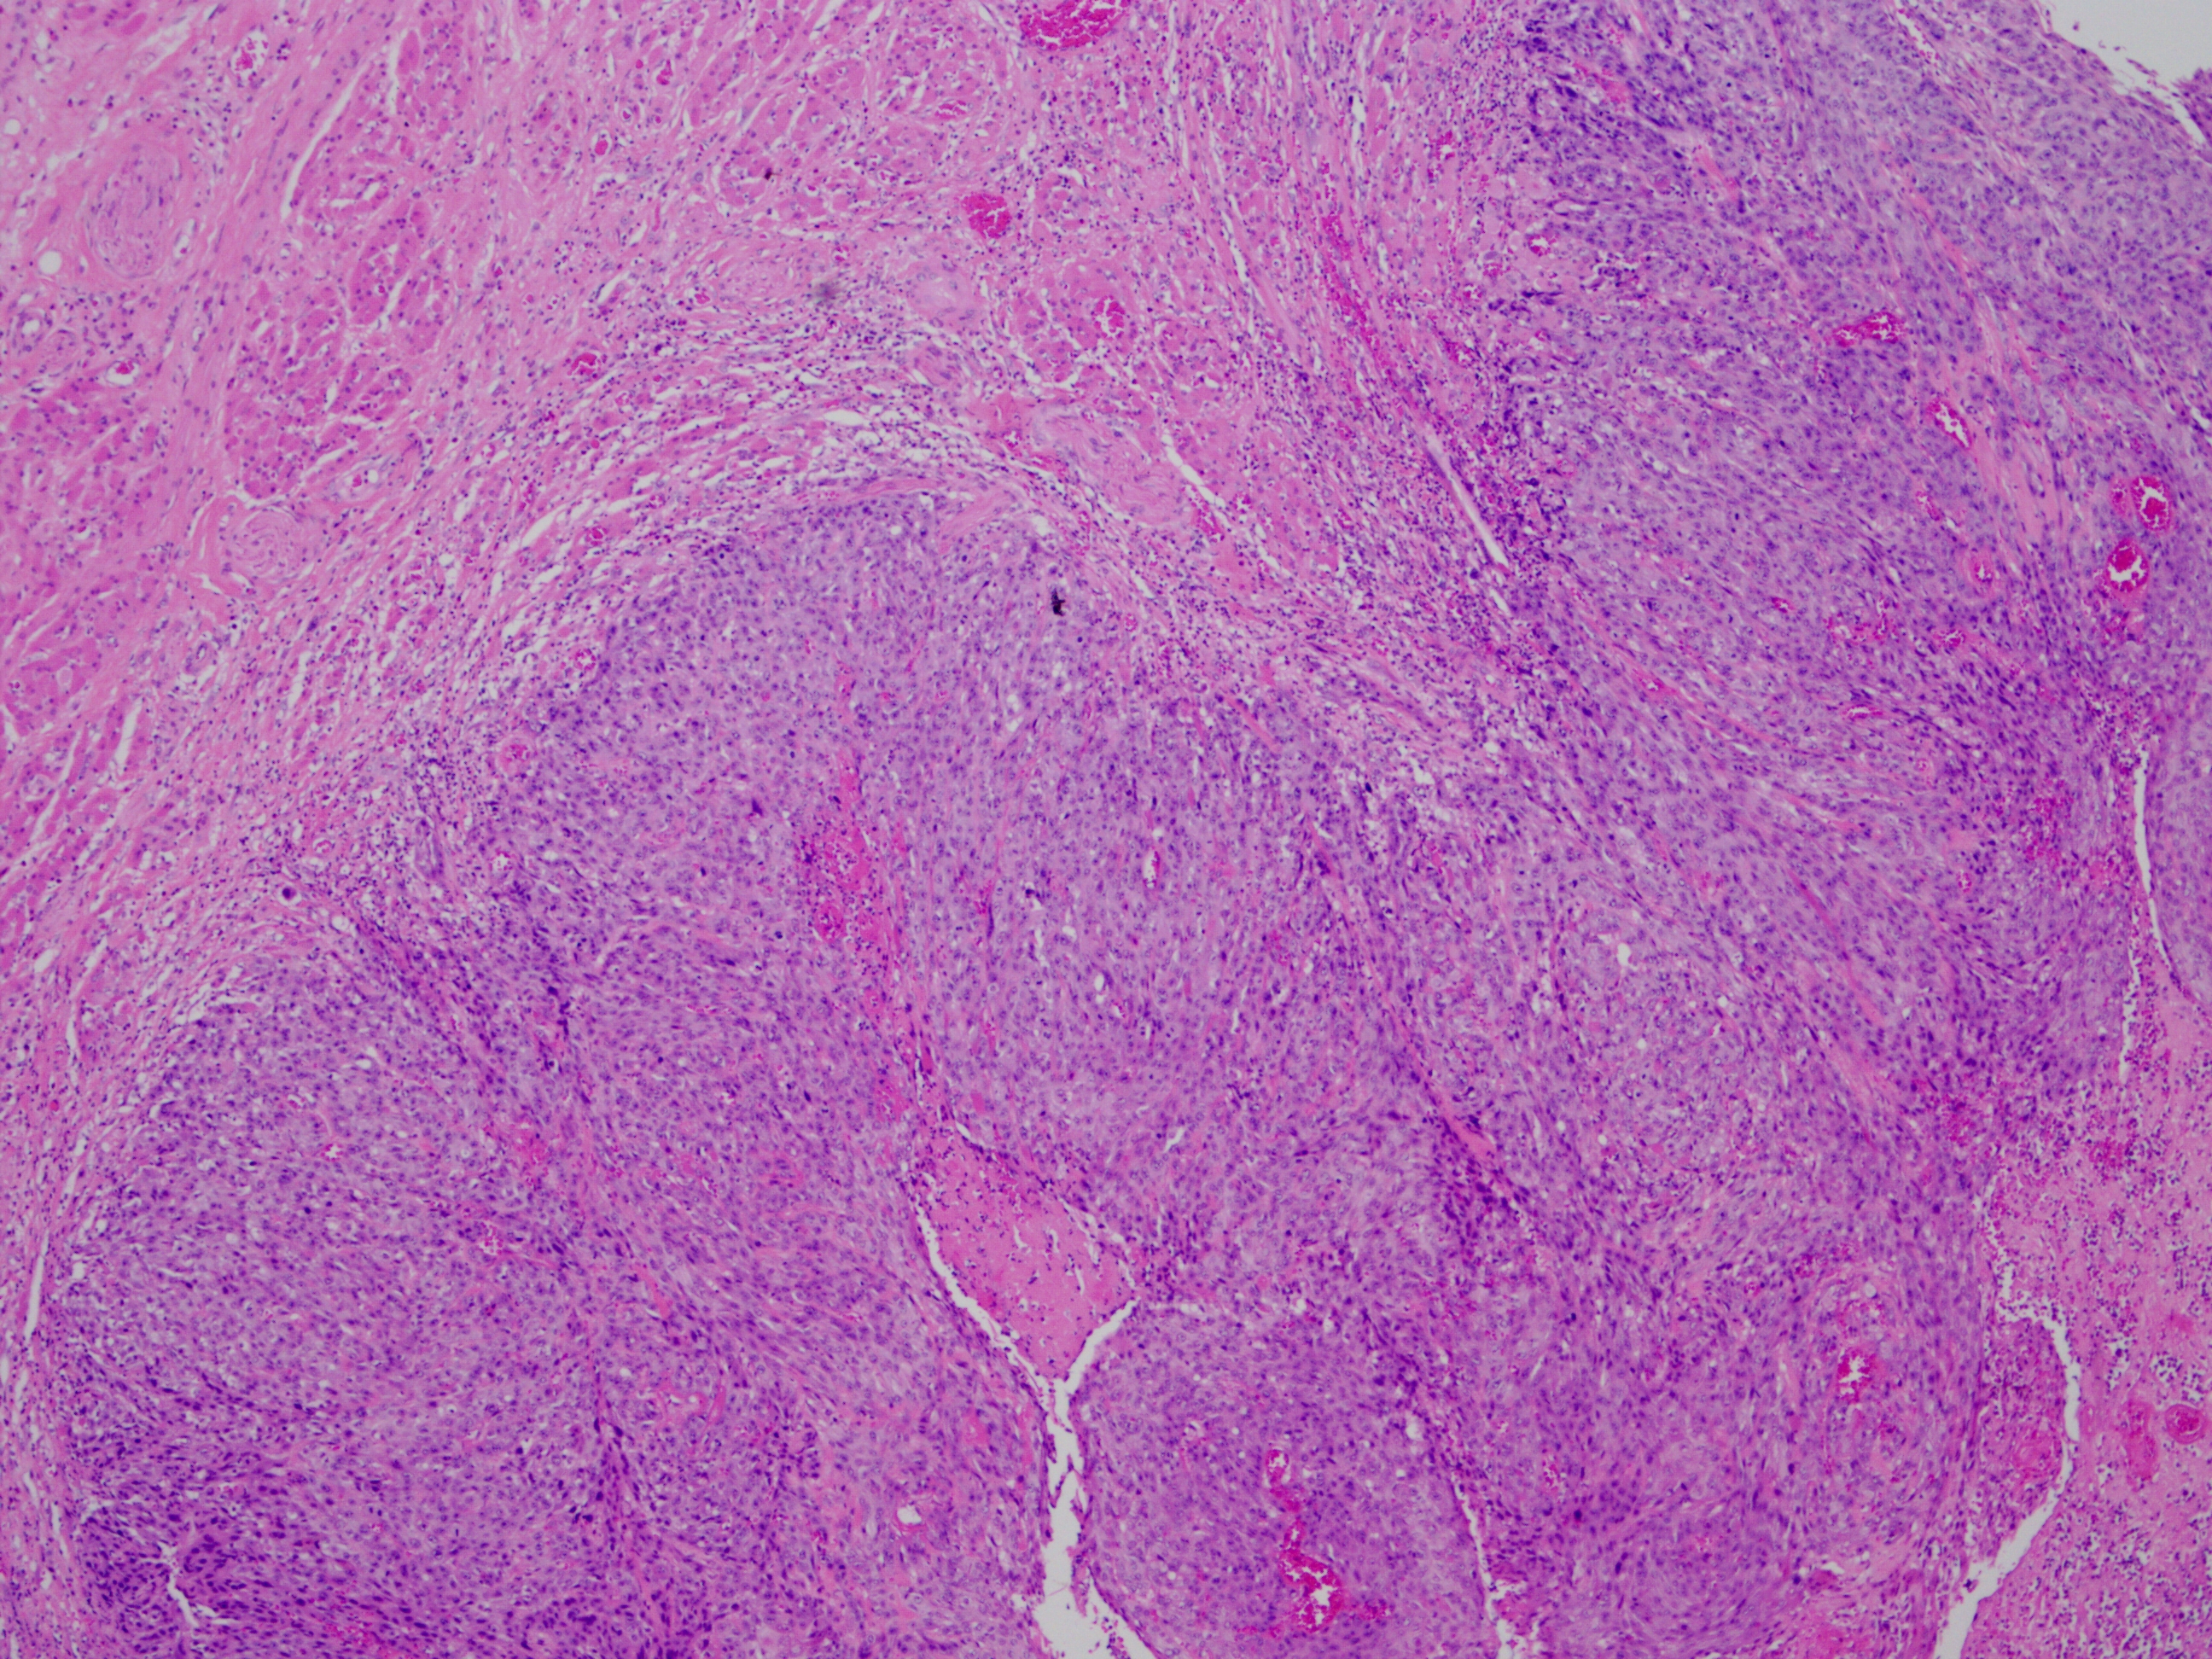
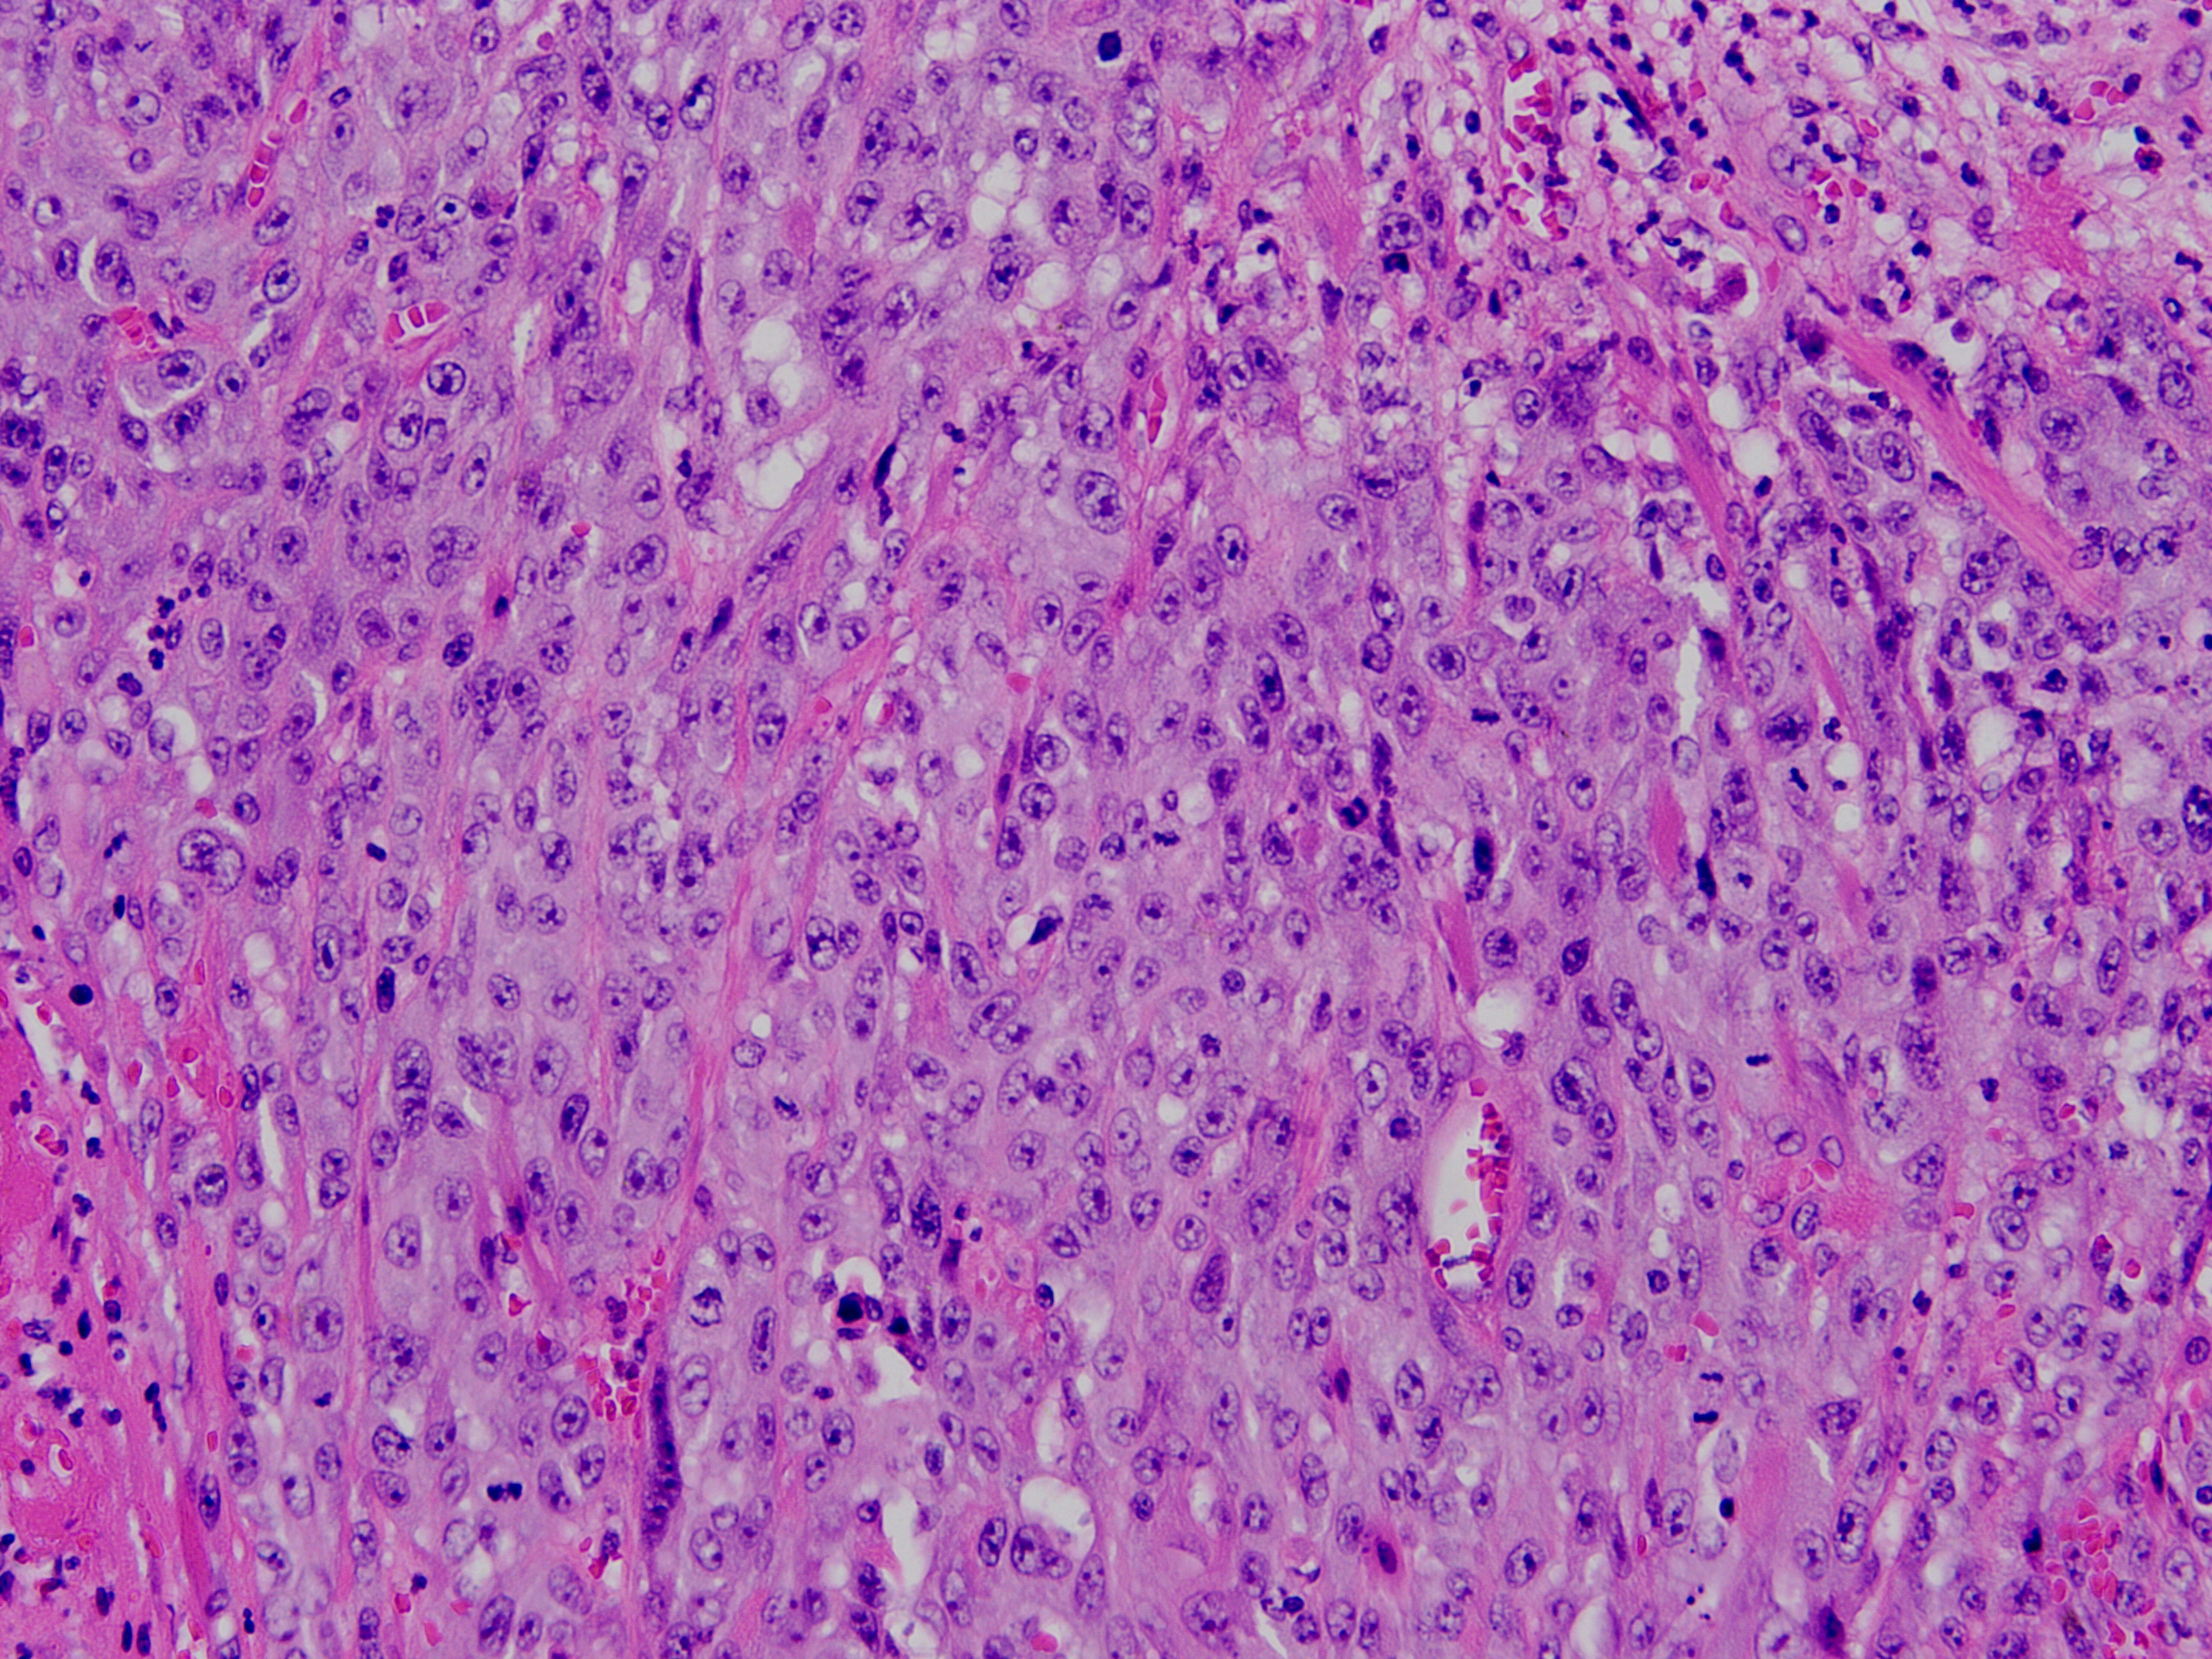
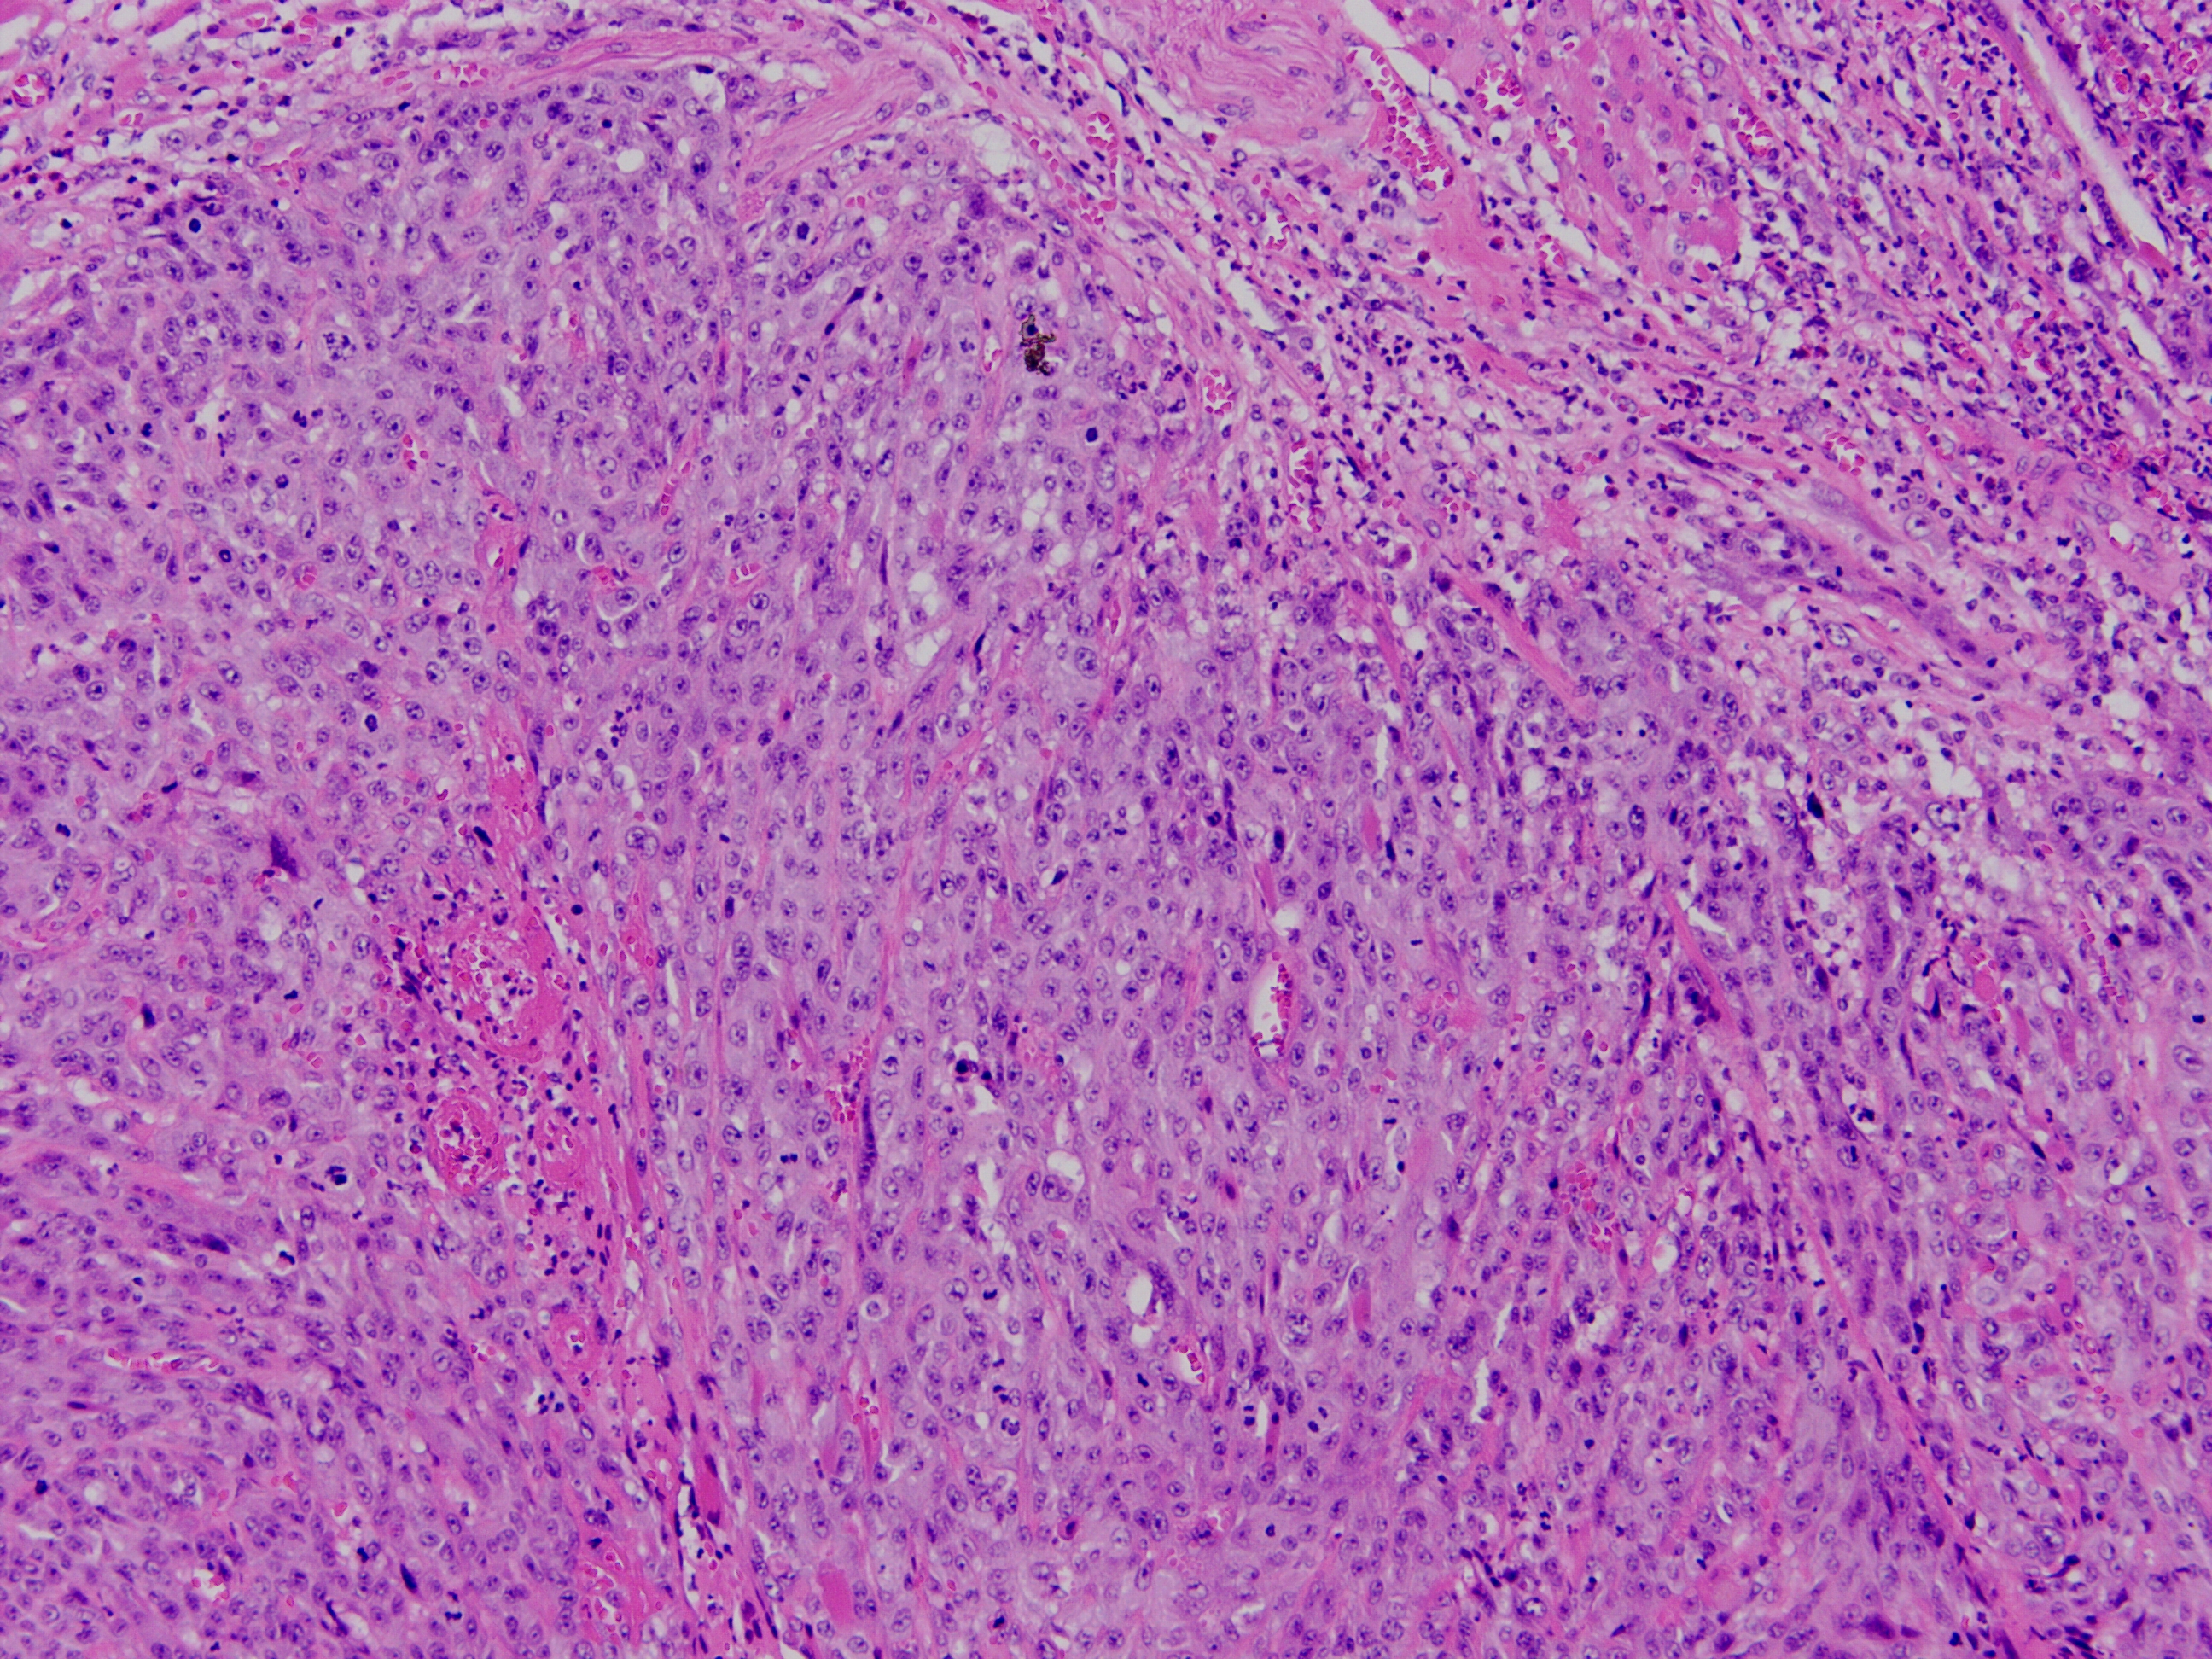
H&E section from the tongue showing the tumor core at original magnifications of x40, x200 and x100, in that order.
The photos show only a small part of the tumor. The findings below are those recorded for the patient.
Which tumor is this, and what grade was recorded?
Squamous cell carcinoma (SCC), poorly differentiated.
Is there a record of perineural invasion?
No.
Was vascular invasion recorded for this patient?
No.
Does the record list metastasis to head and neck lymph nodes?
No, none was recorded.
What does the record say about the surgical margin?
Negative.